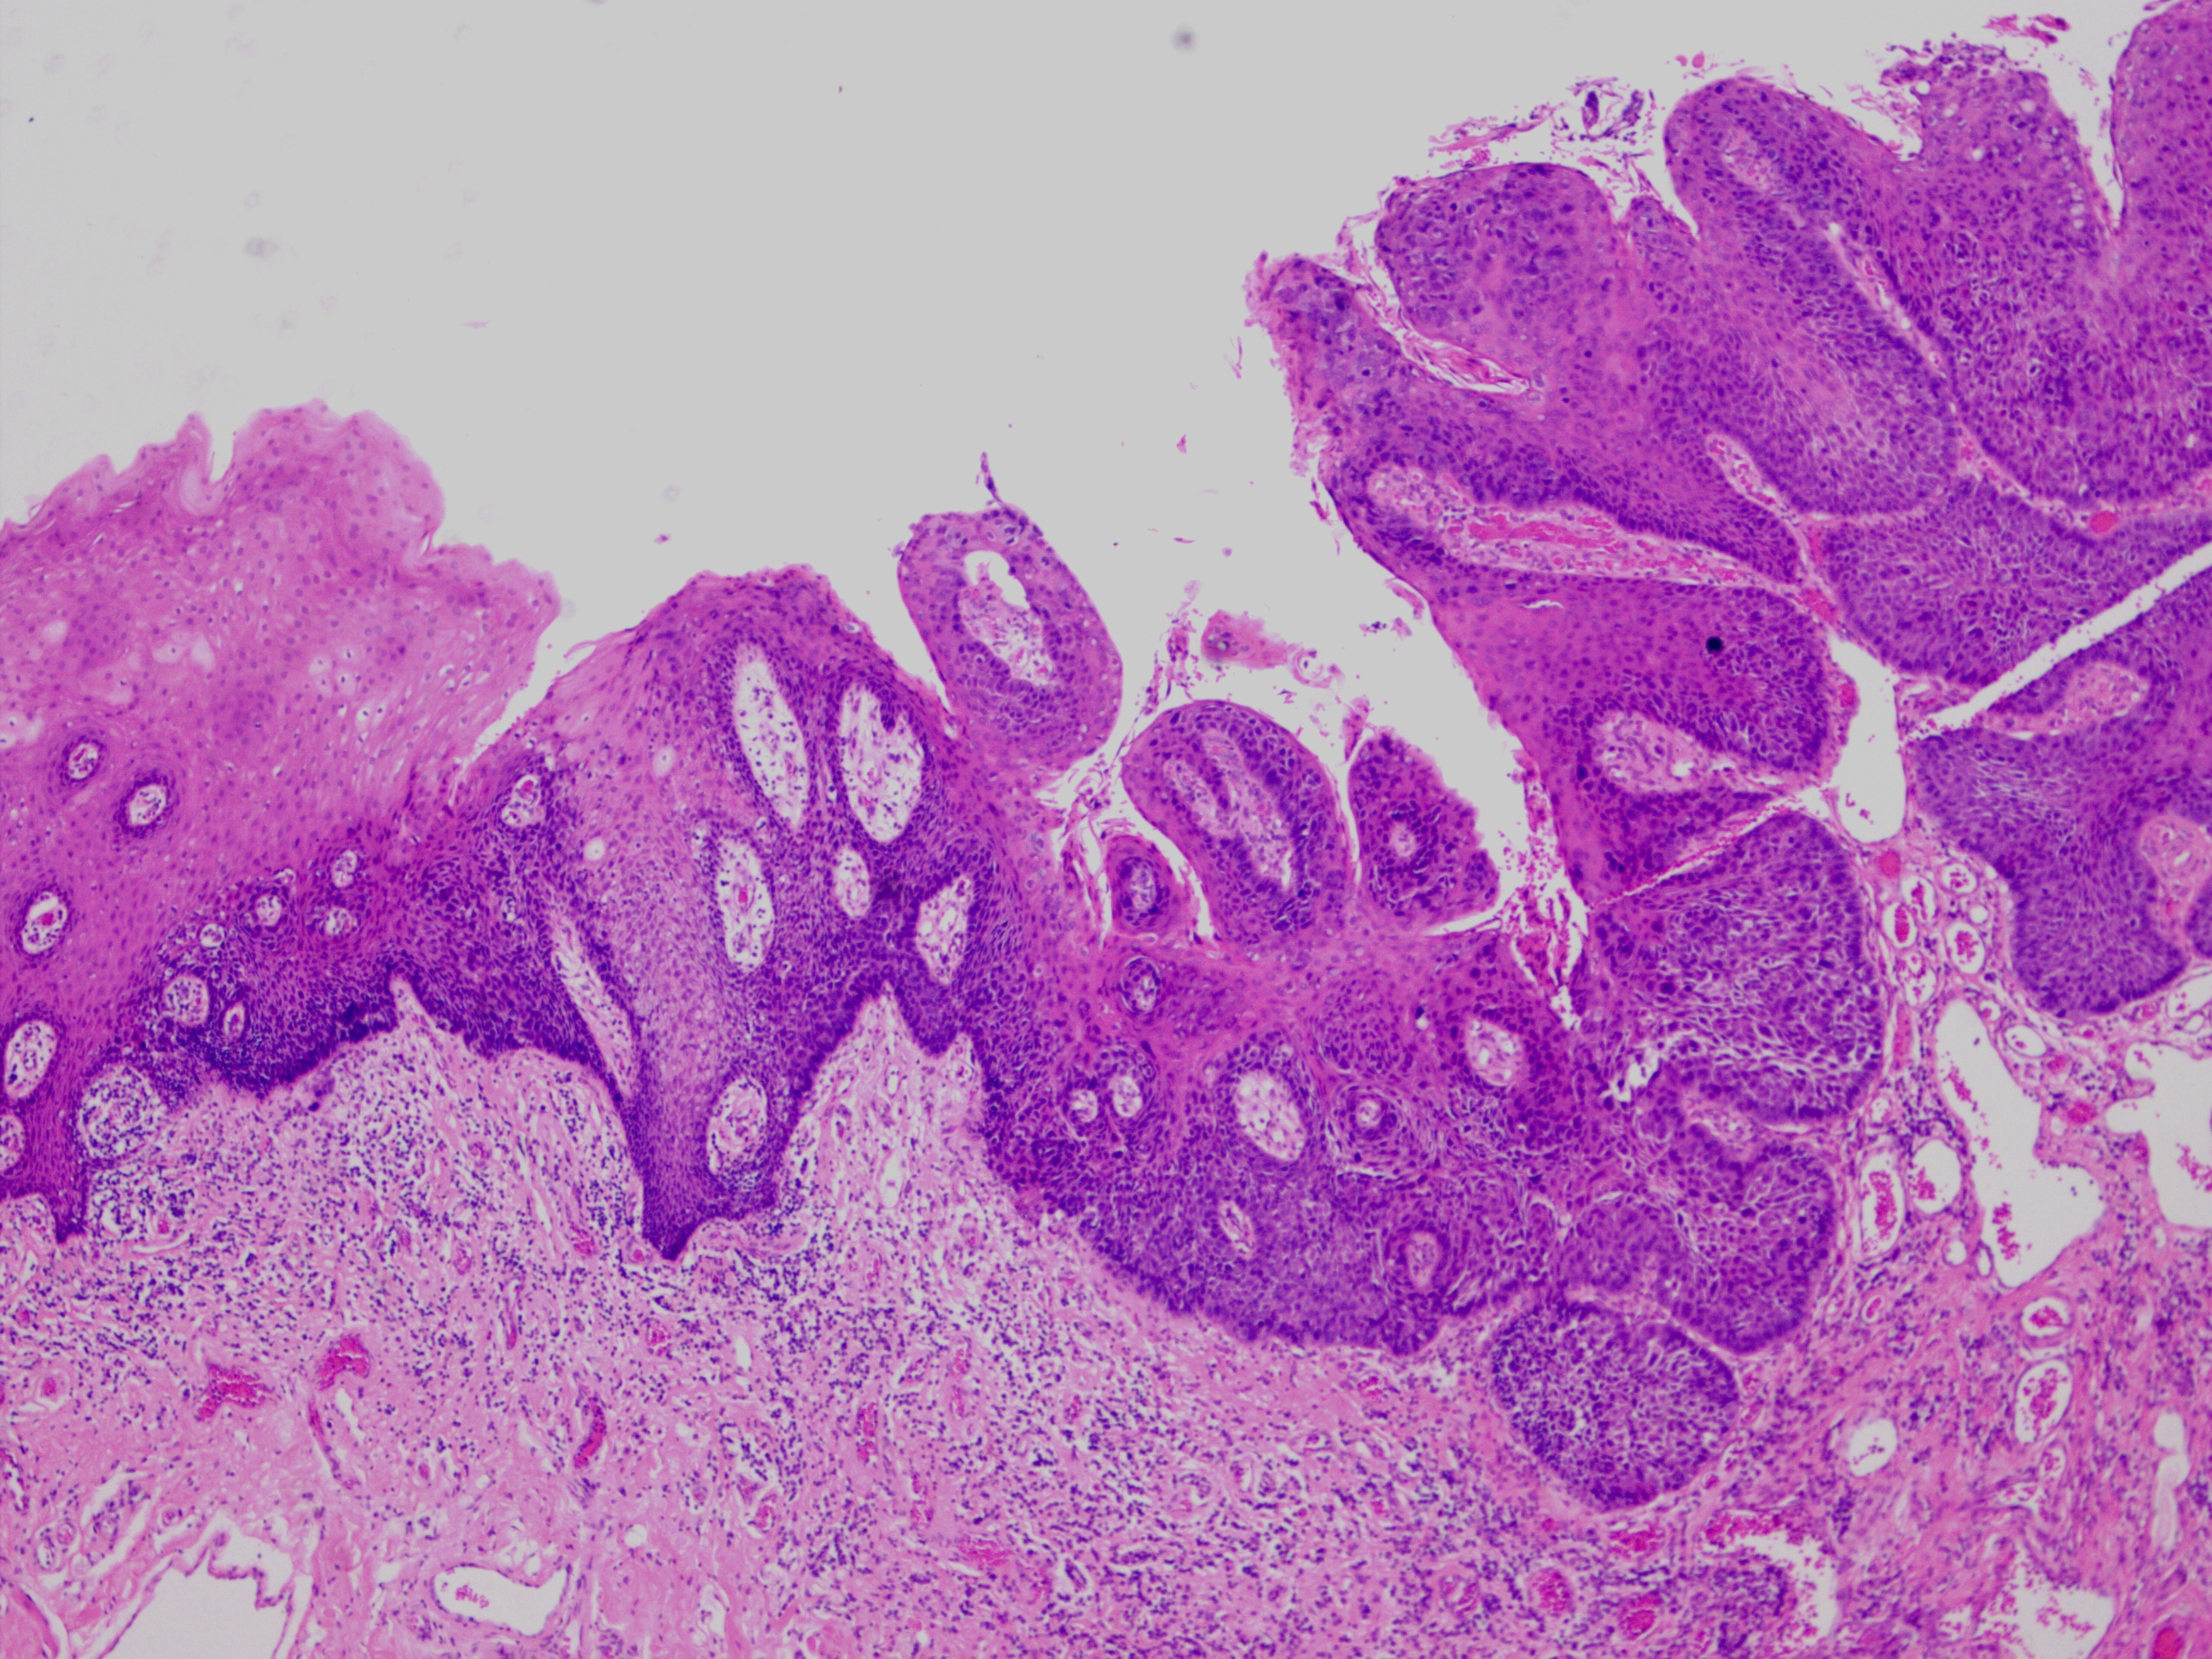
Figure 1. H&E, 4× objective.
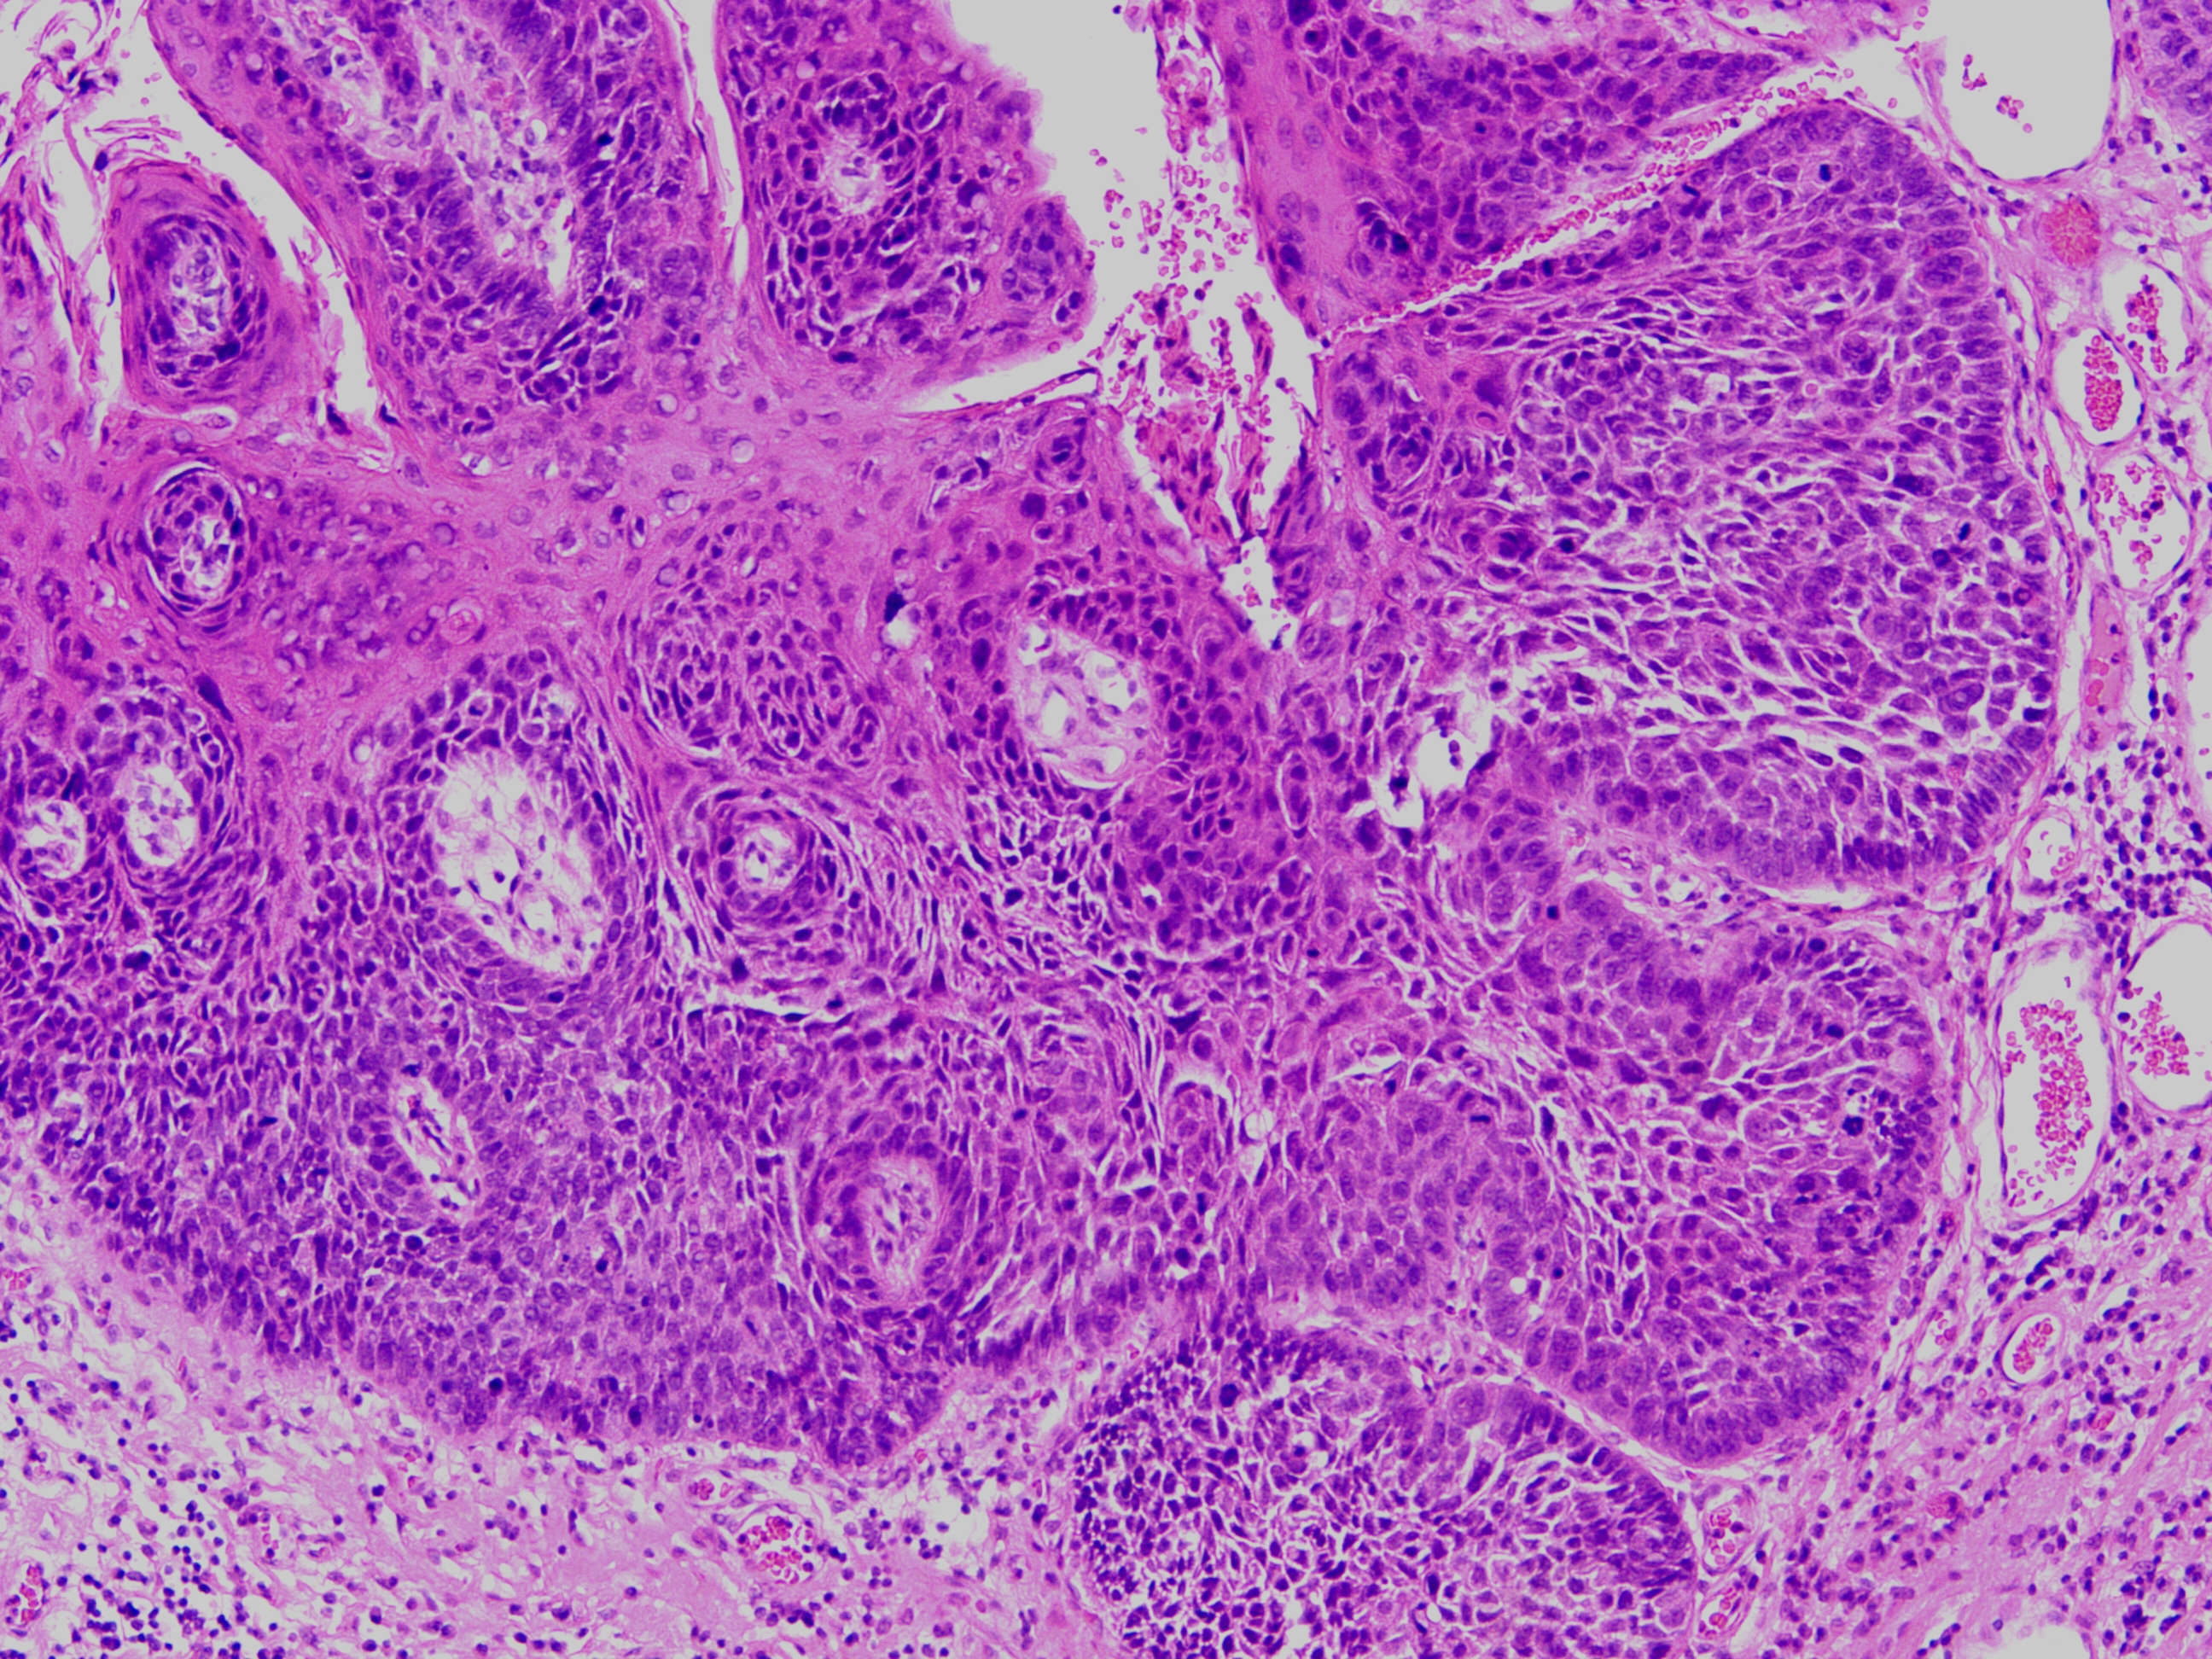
Figure 2. H&E, 10× objective.
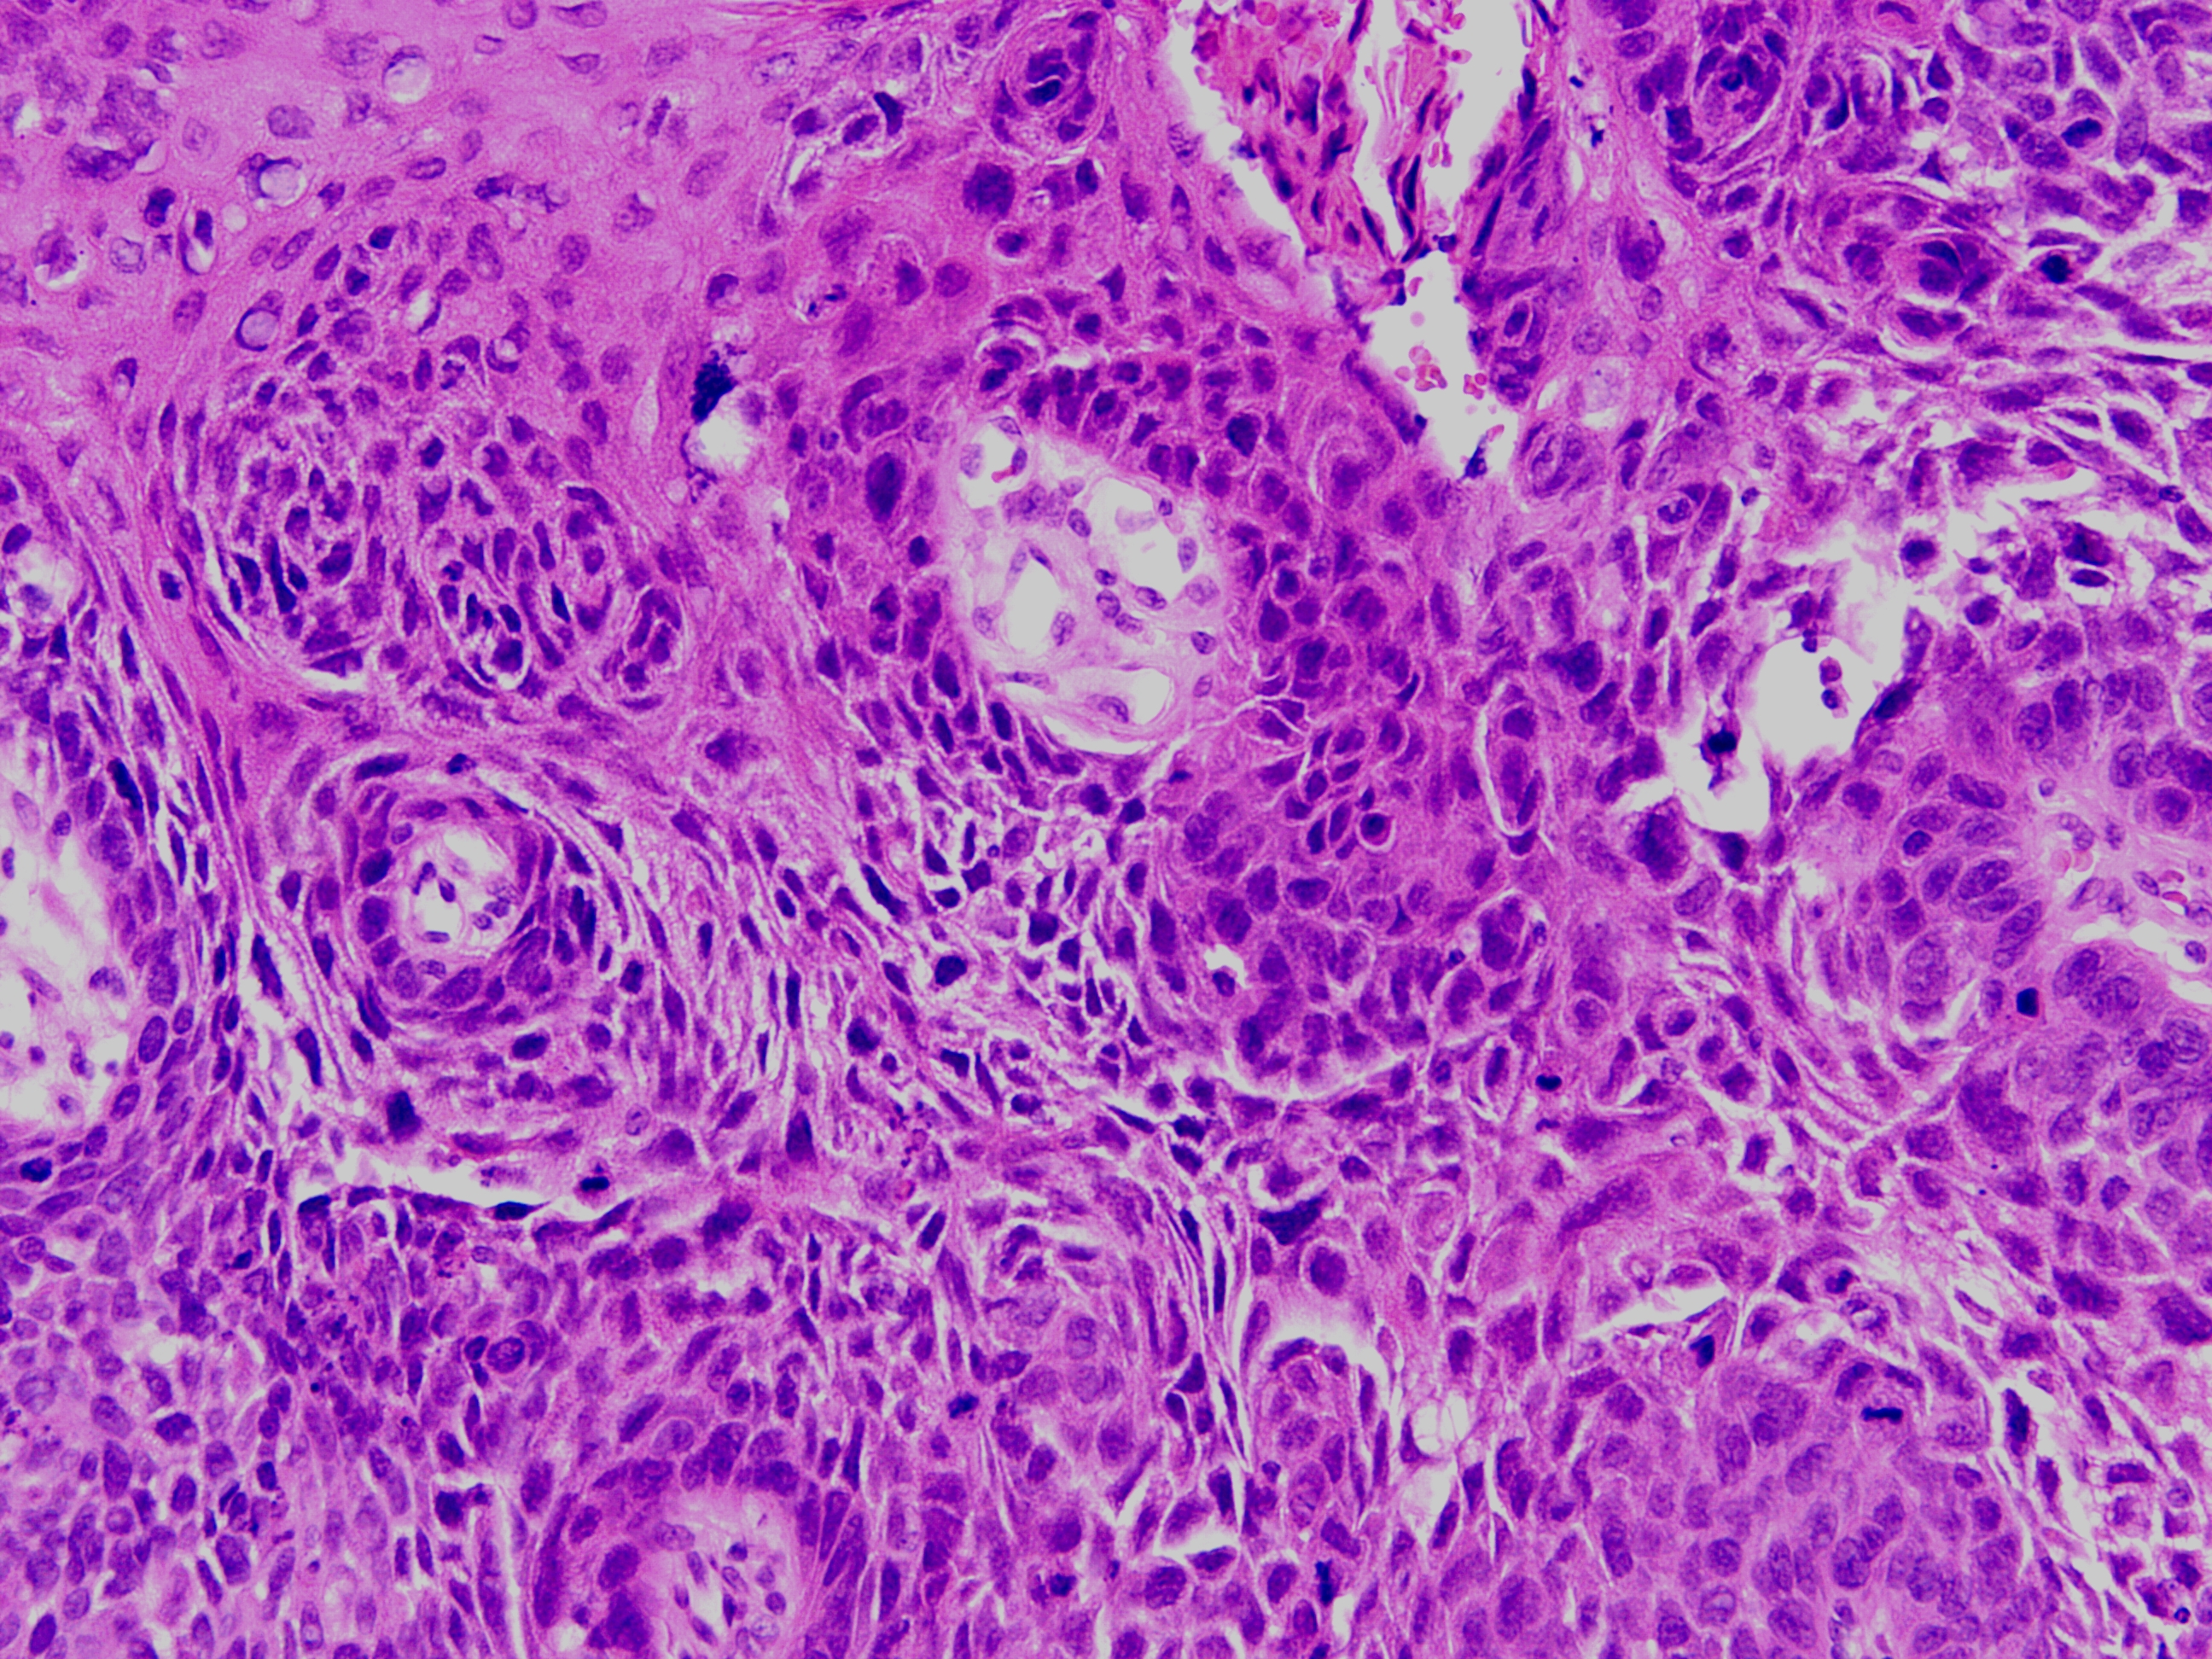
Figure 3. H&E, 20× objective.
Histology of a lesion of the oropharynx or palate (H&E). The pathologist photographed the tumor.
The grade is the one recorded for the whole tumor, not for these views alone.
Diagnosis: squamous cell carcinoma
Histologic grade: well differentiated